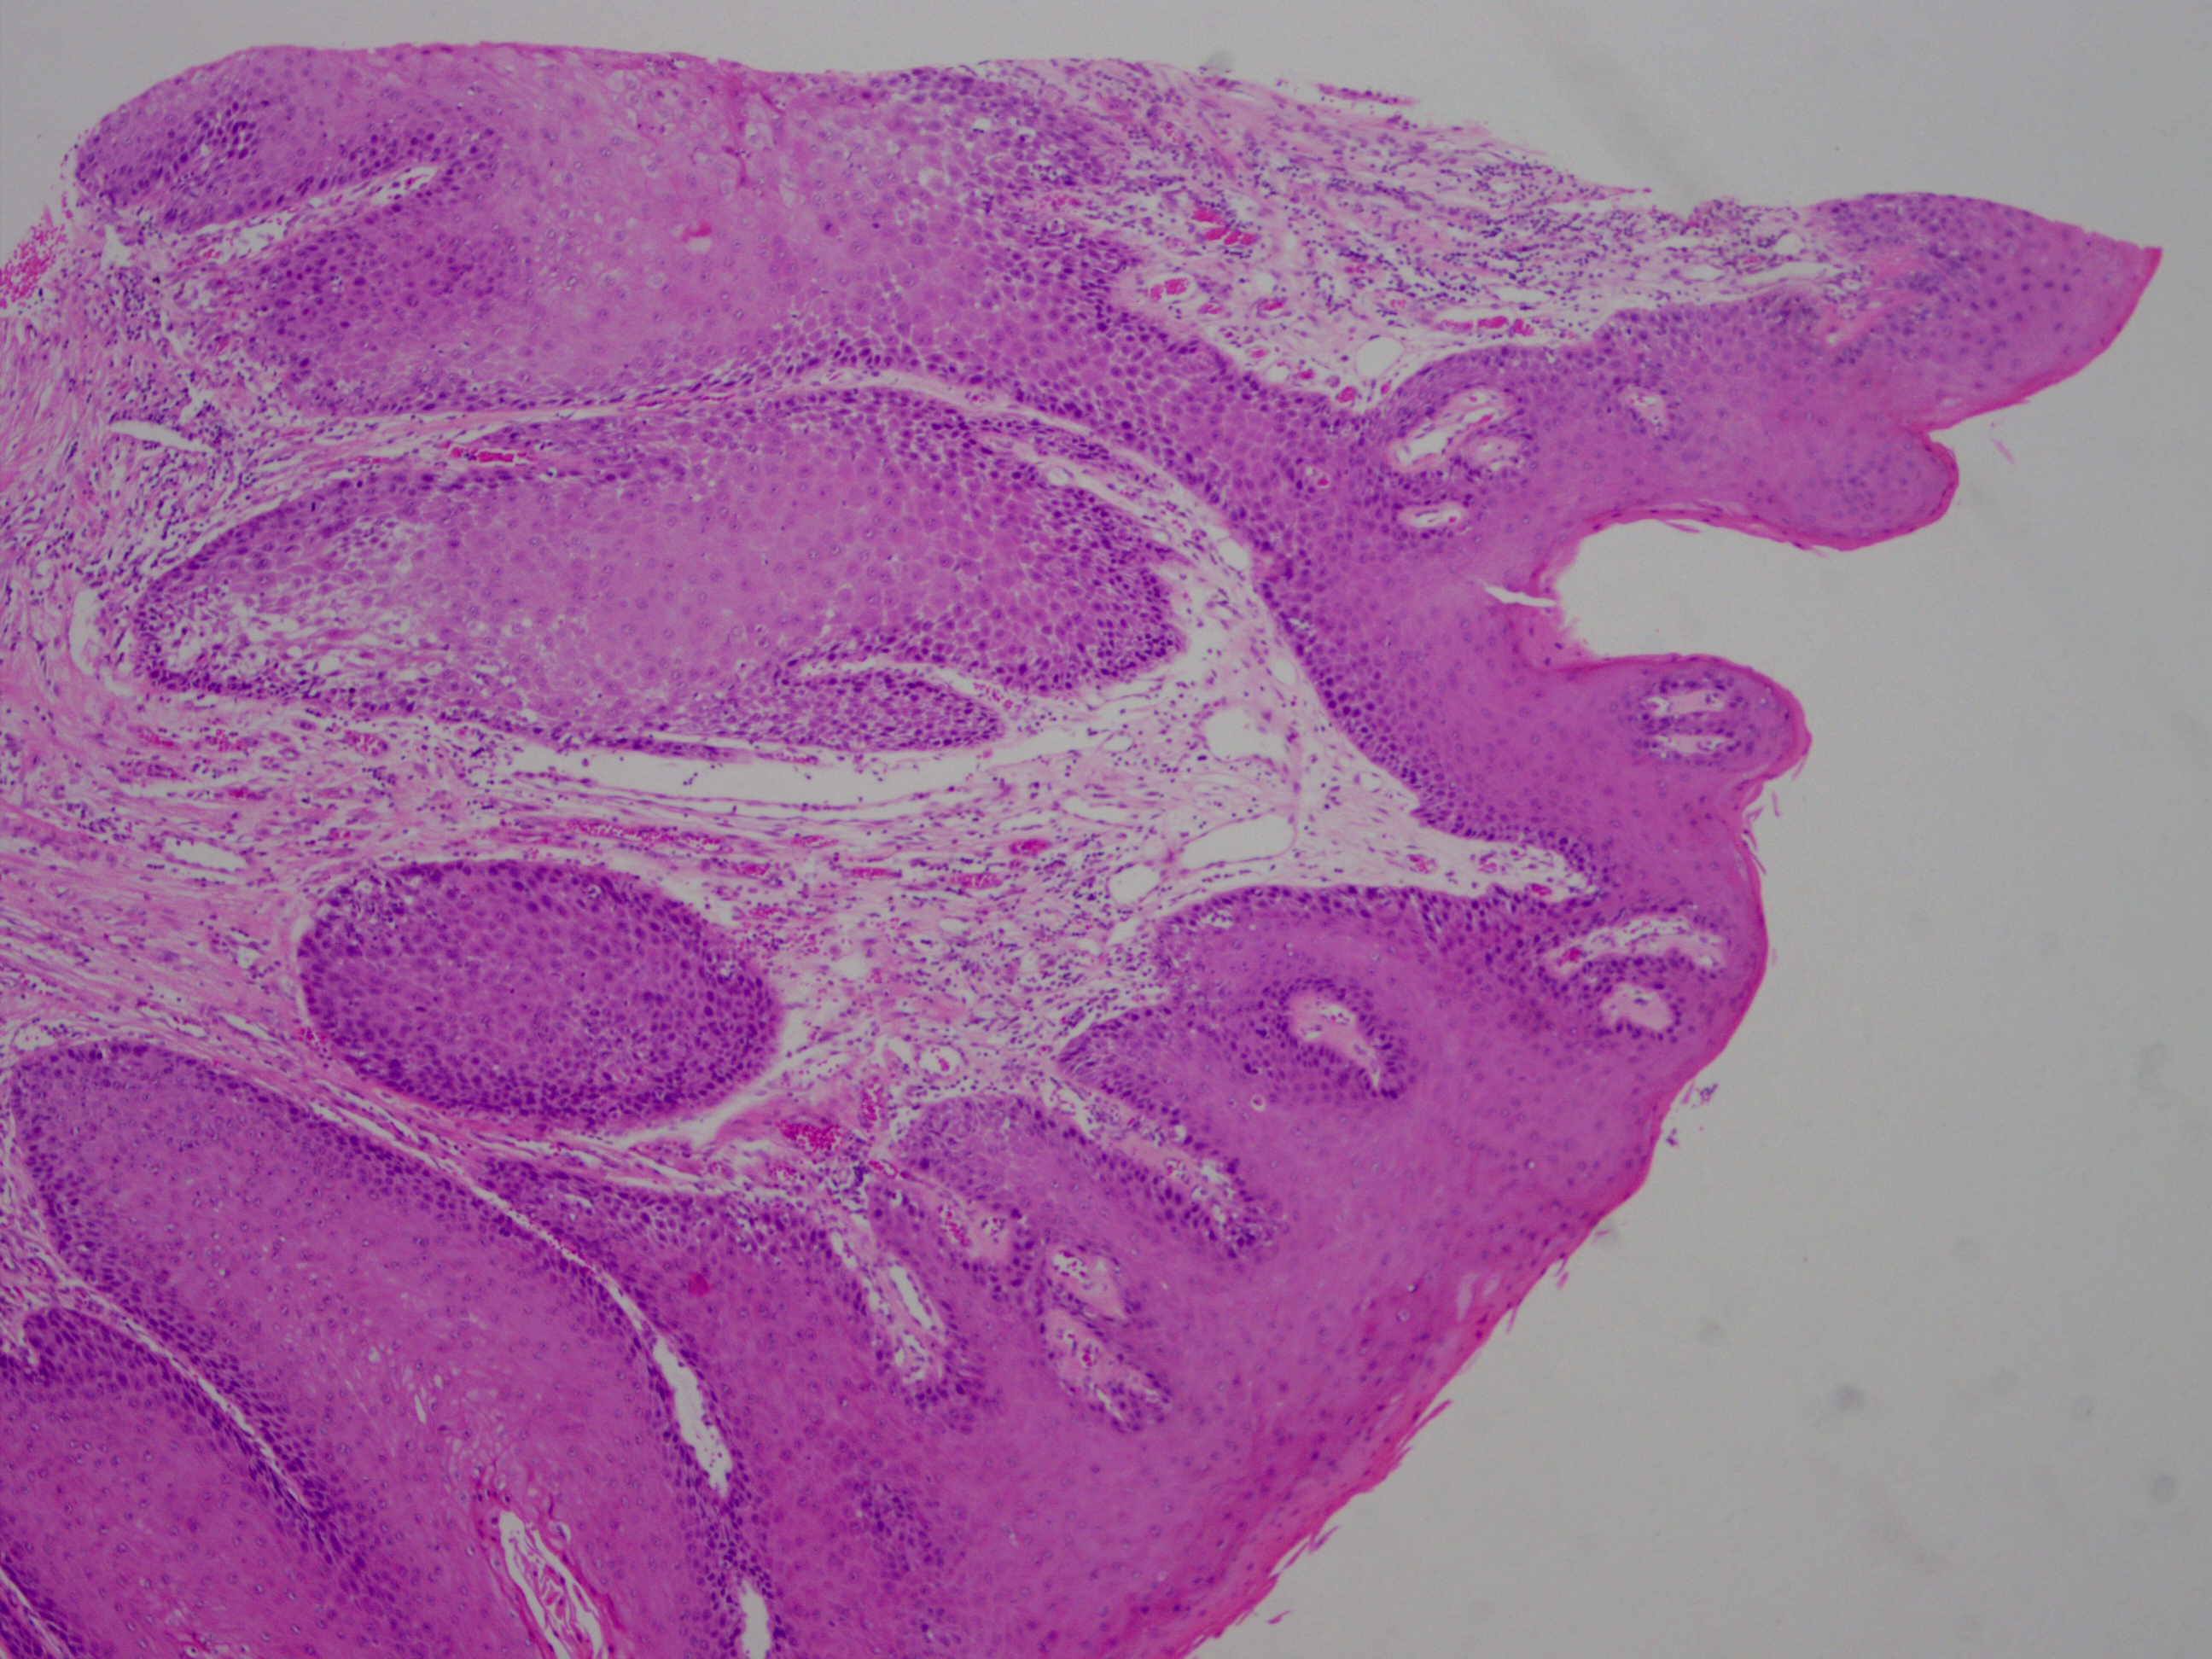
Figure 1. H&E, original magnification x40.
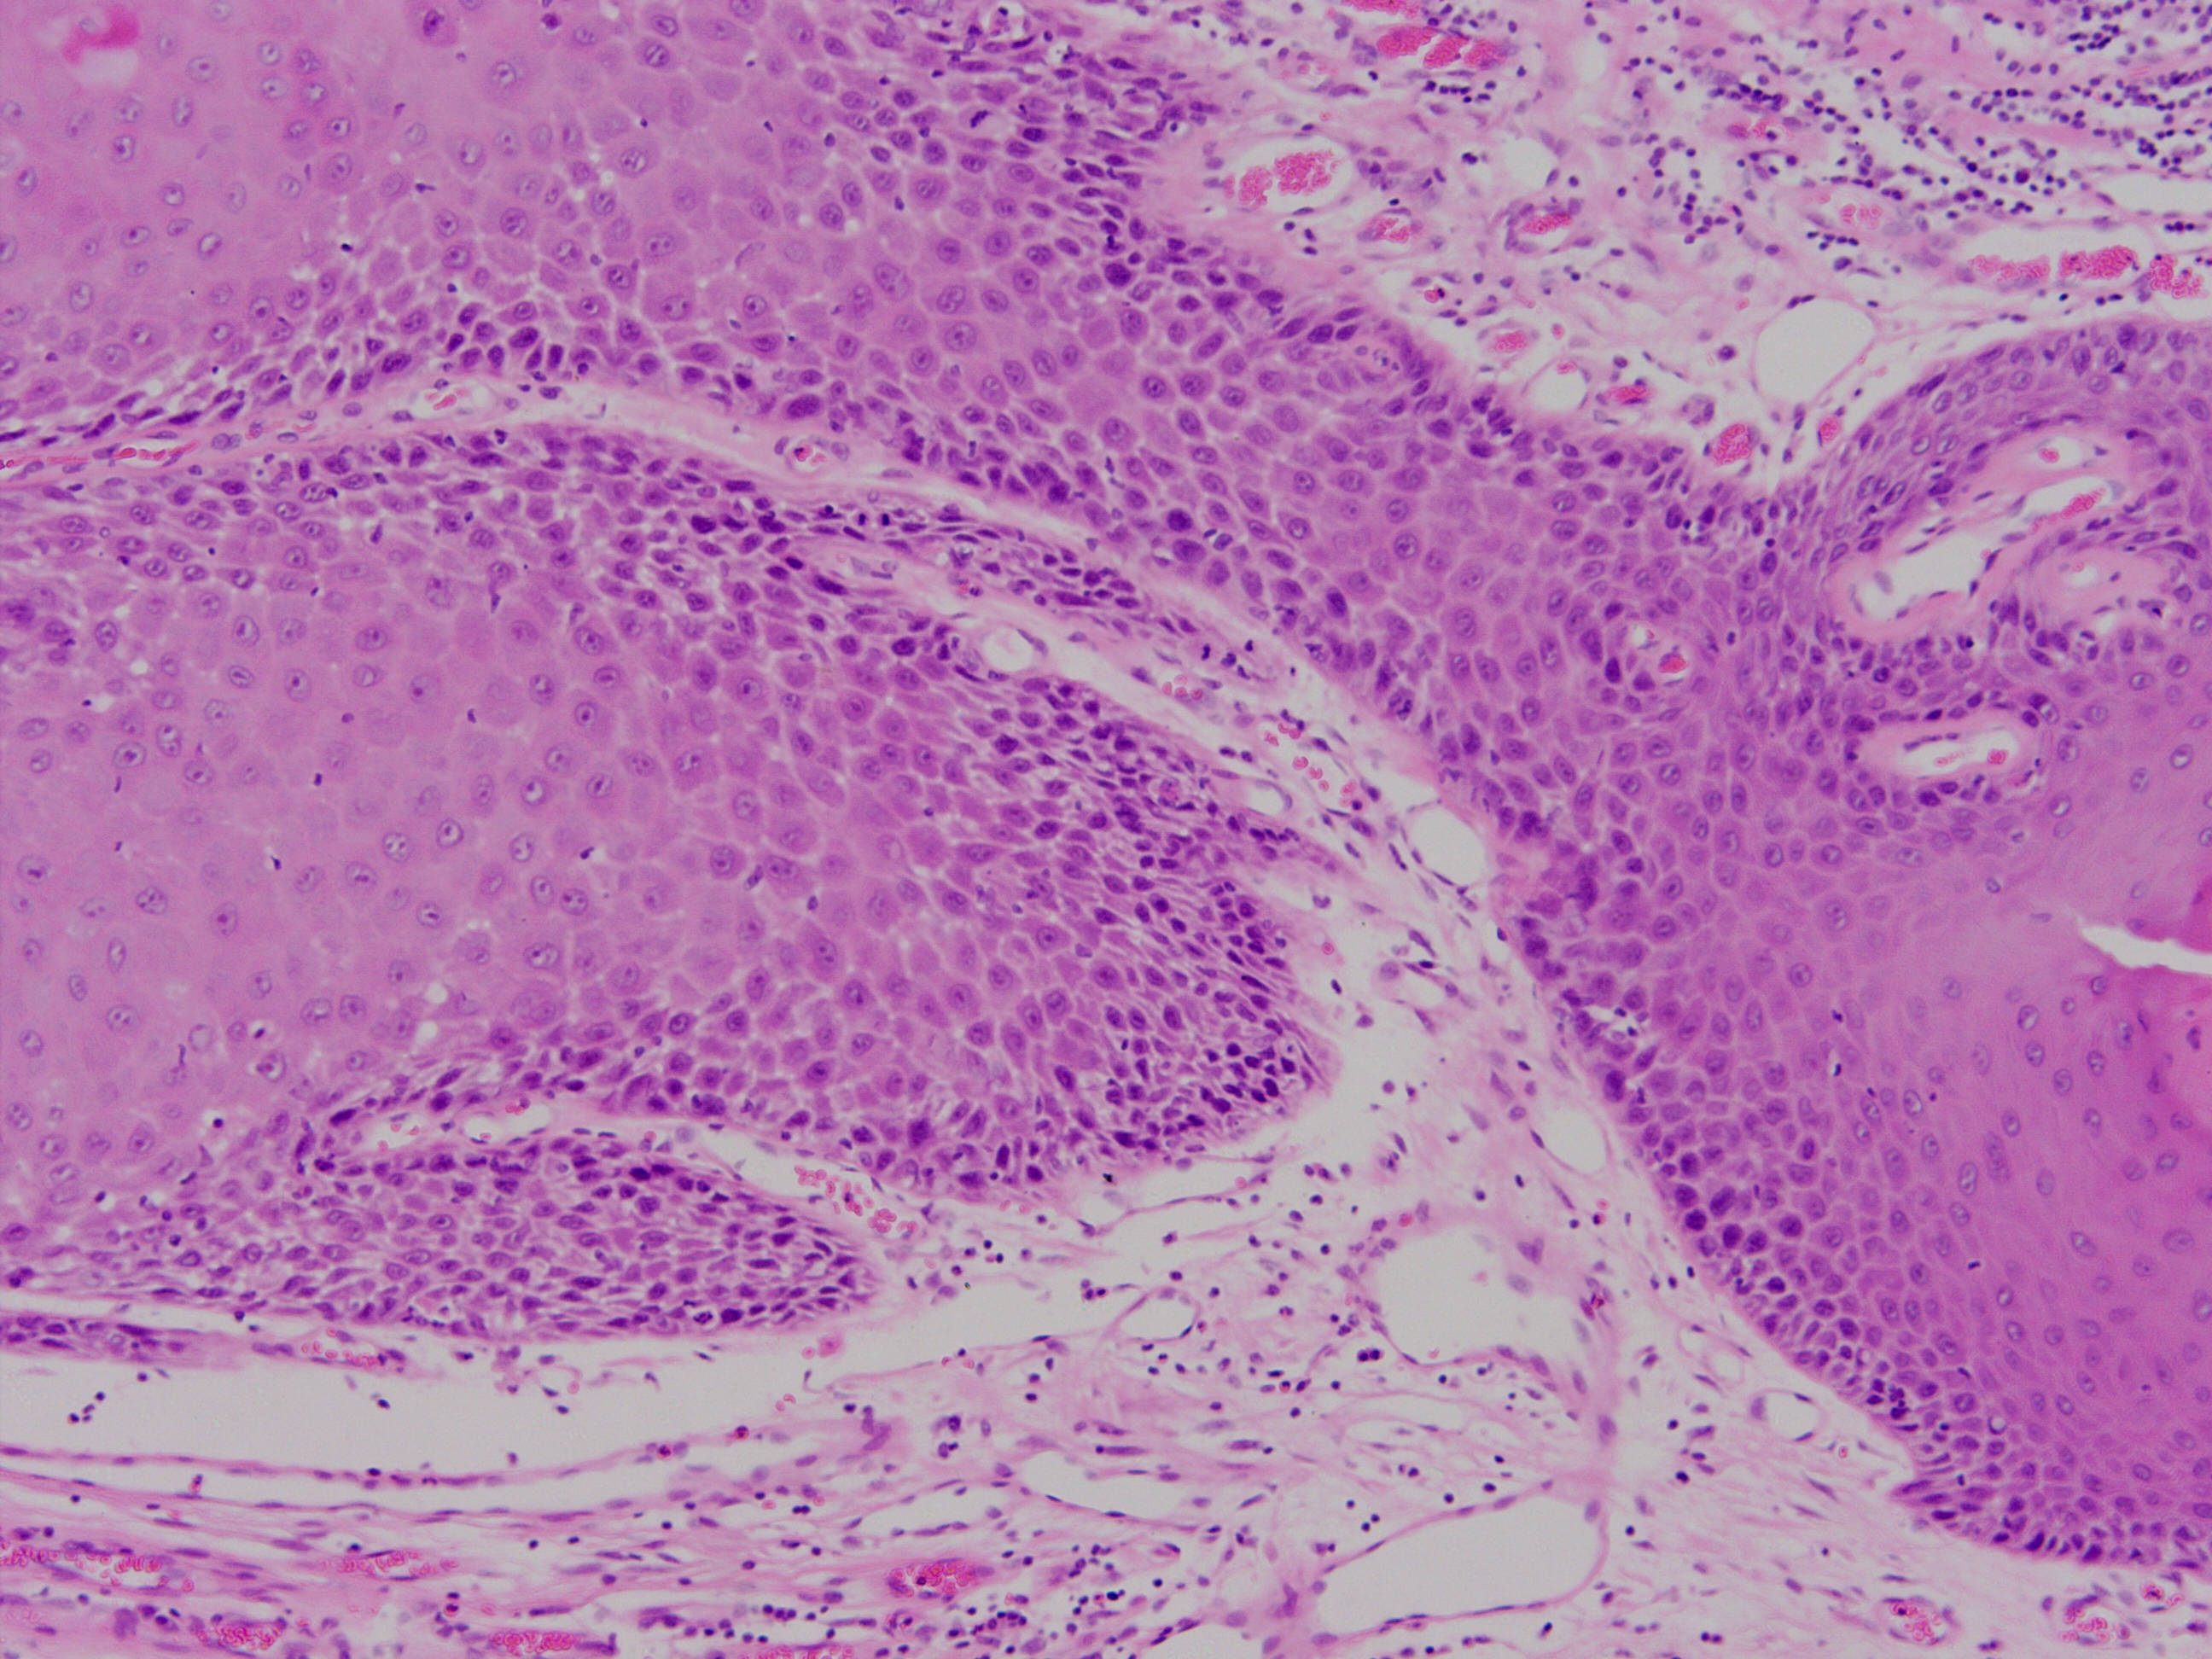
Figure 2. H&E, original magnification x100.
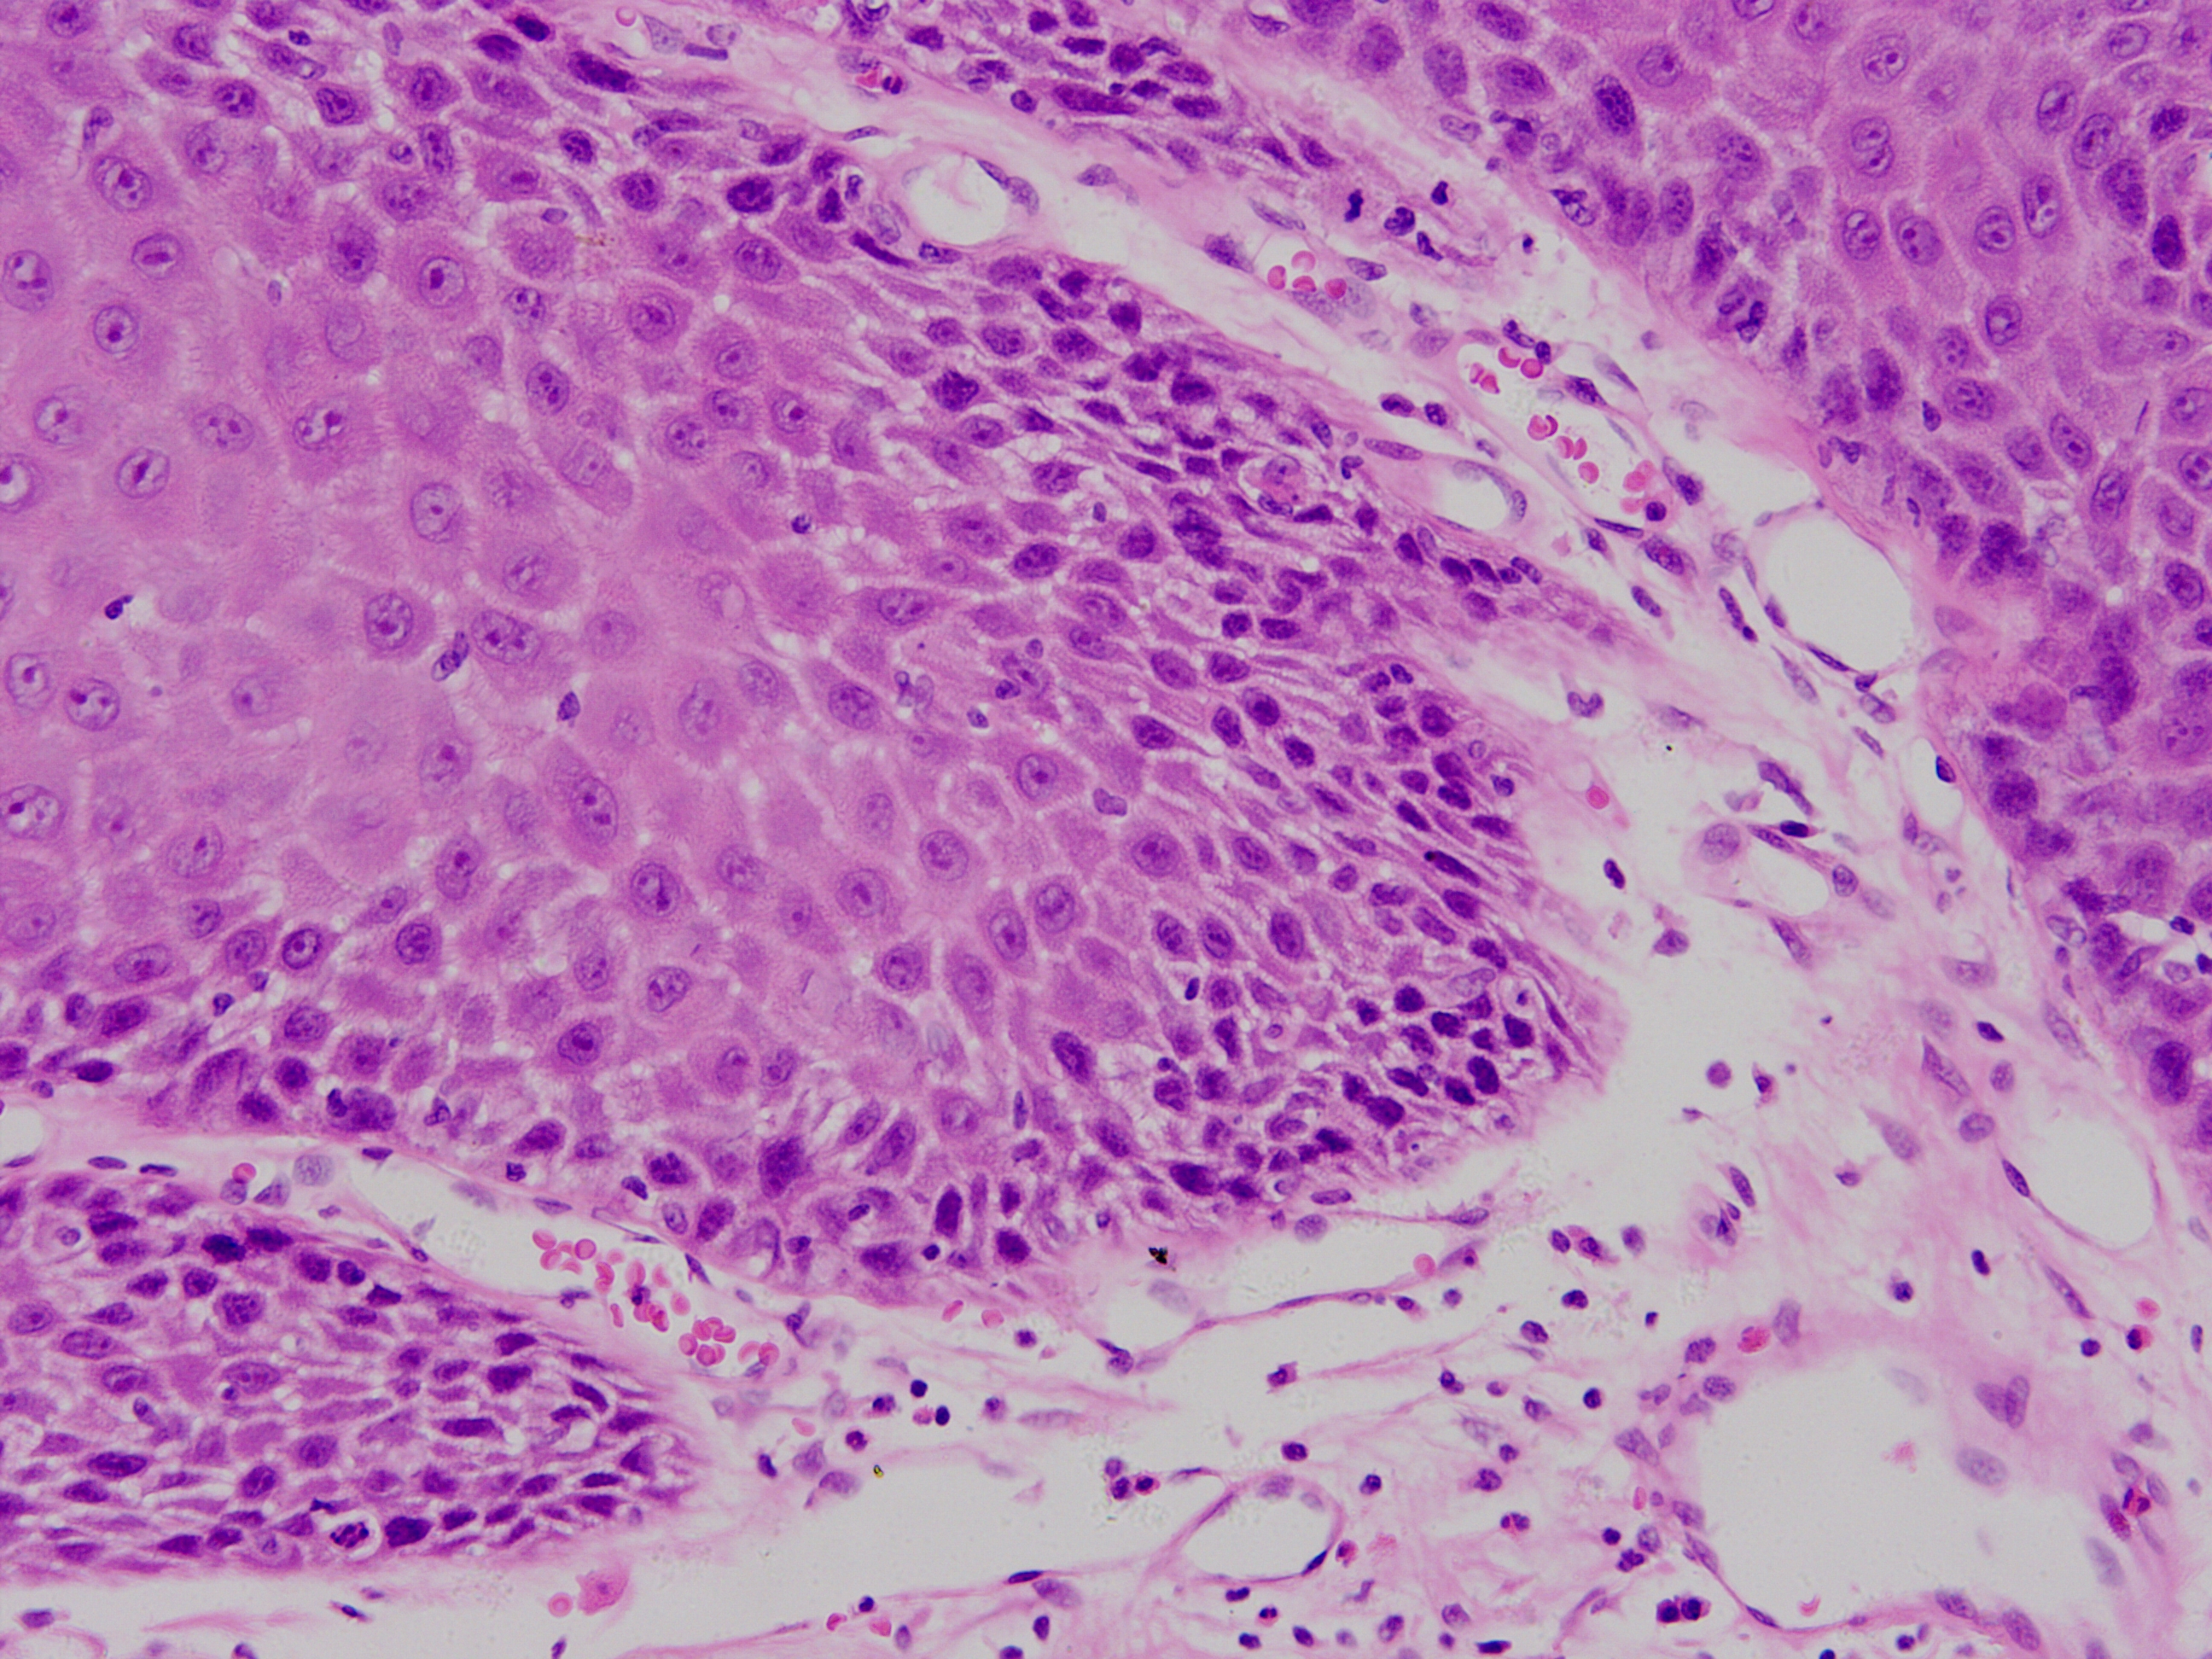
Figure 3. H&E, original magnification x200.
H&E section from the inner cheek showing the lesion.
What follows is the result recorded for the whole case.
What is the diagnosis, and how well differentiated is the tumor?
Squamous cell carcinoma (SCC), well differentiated.